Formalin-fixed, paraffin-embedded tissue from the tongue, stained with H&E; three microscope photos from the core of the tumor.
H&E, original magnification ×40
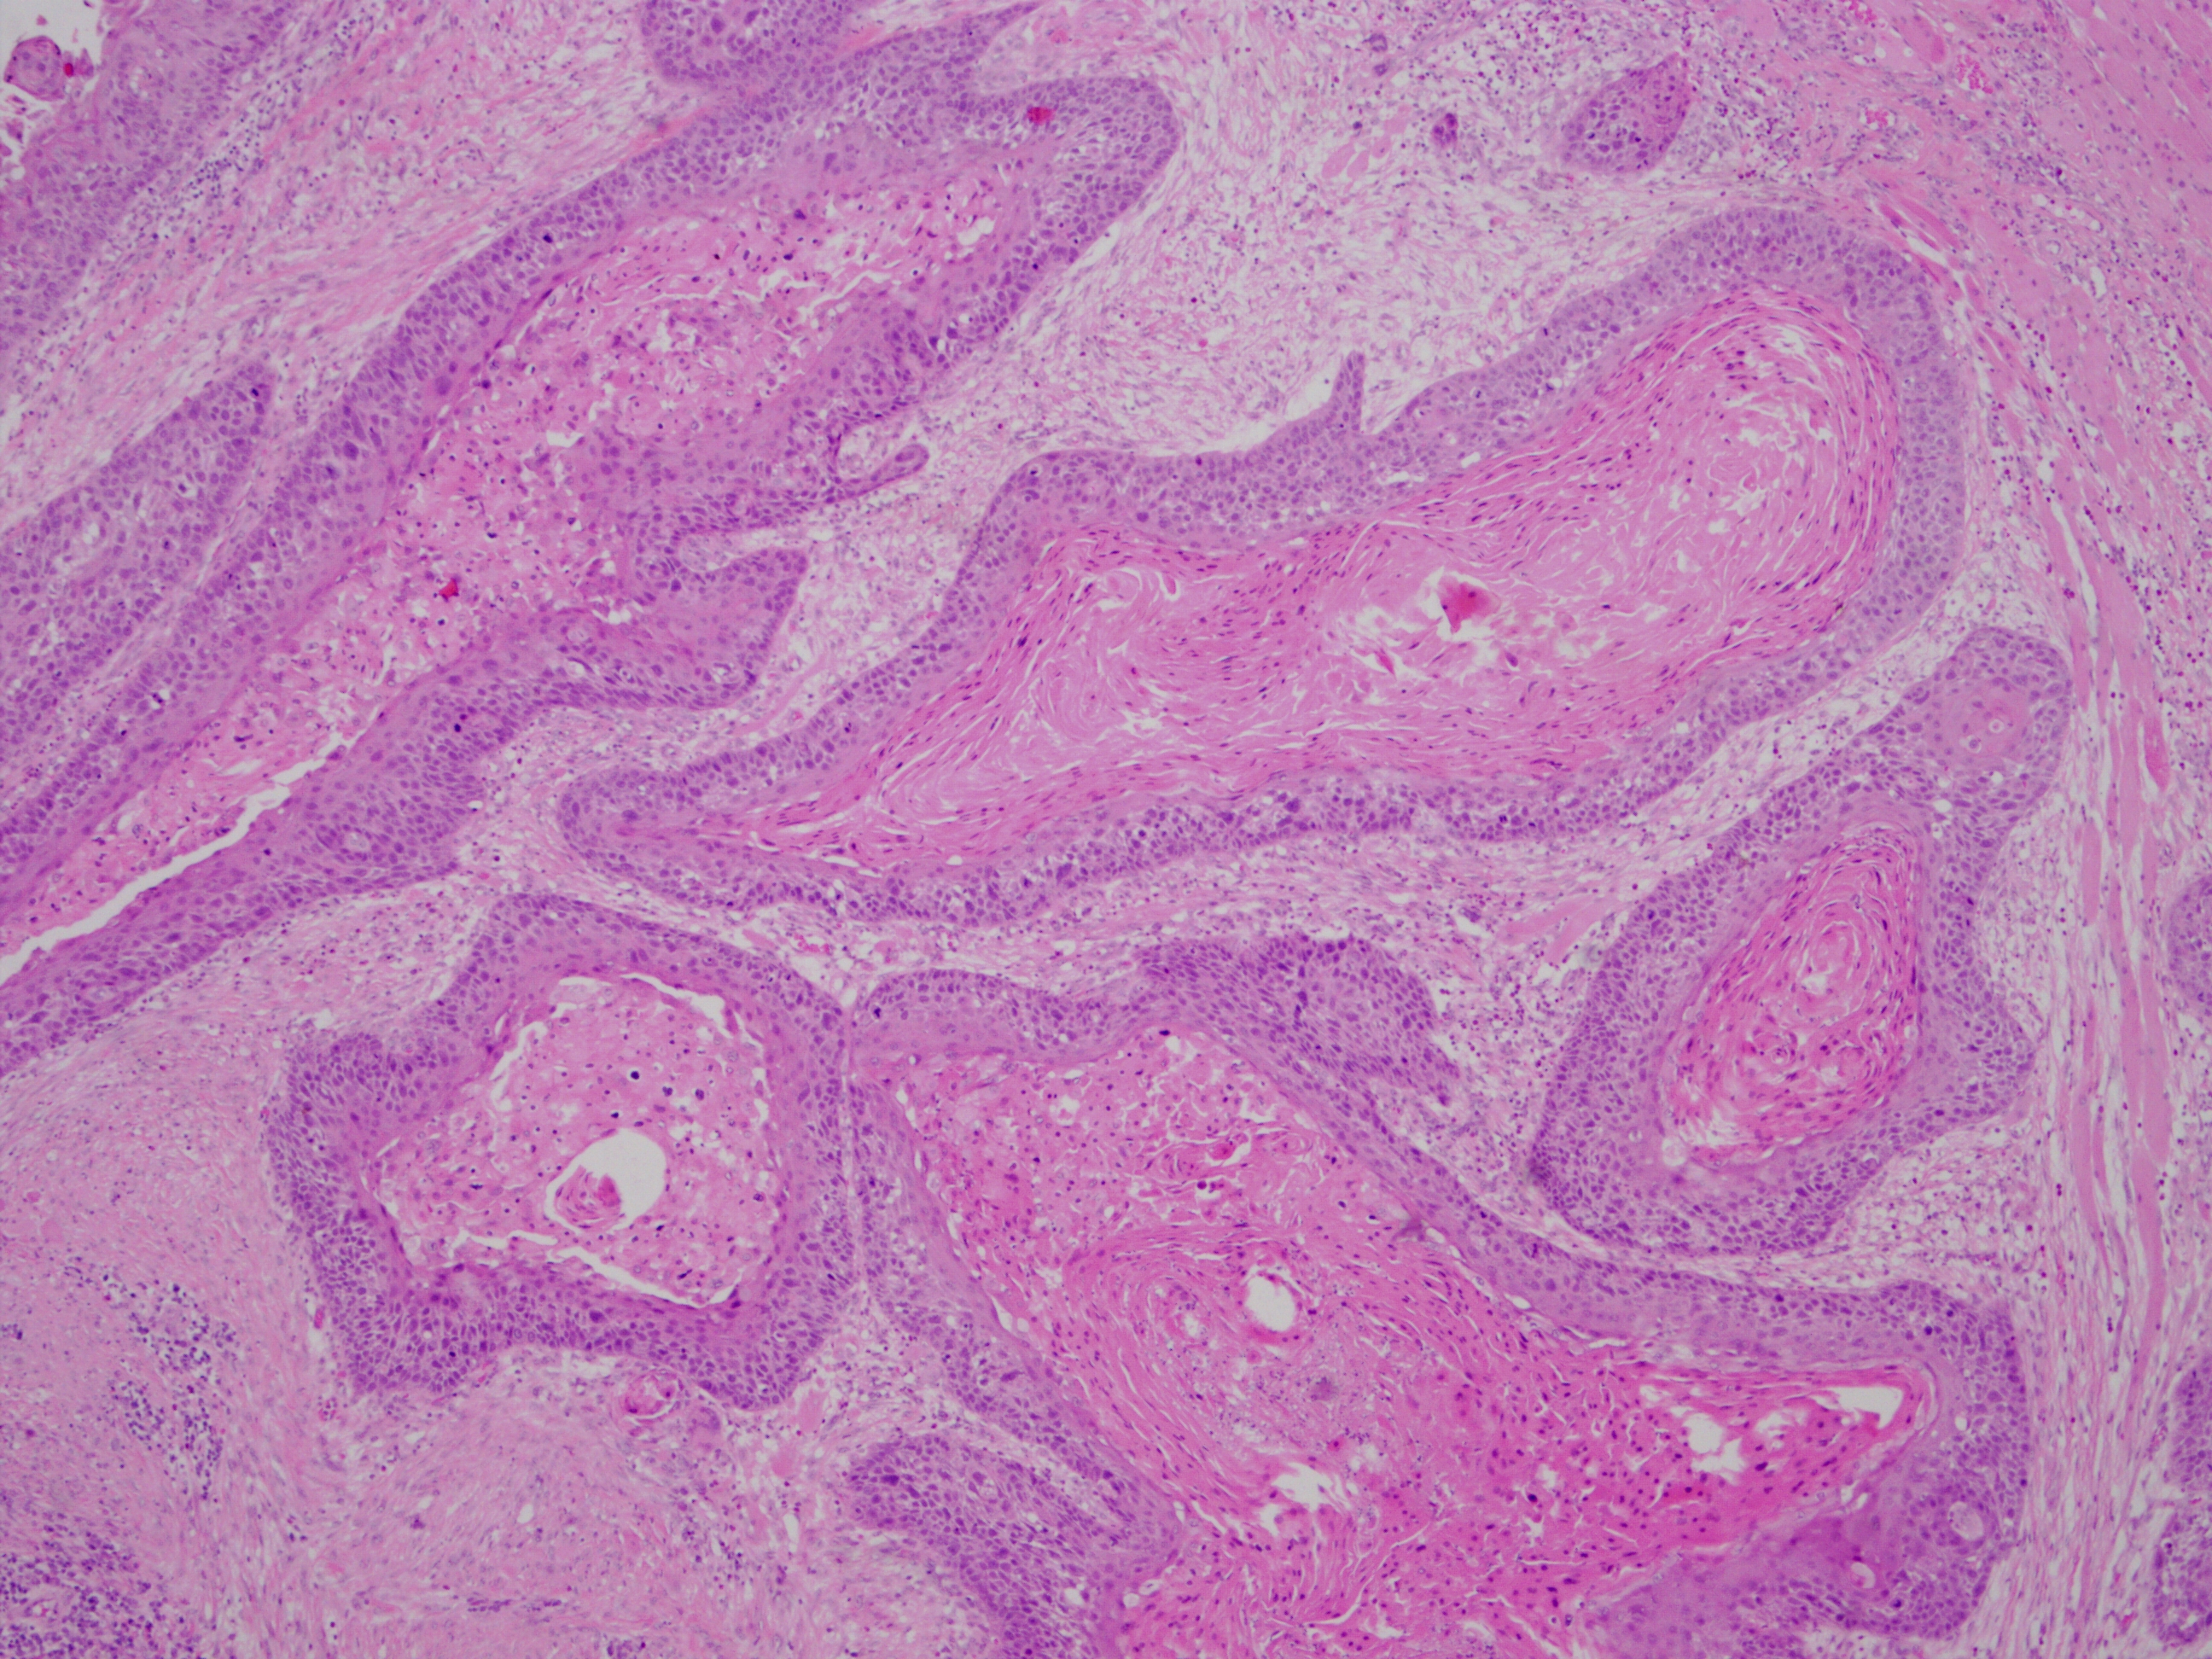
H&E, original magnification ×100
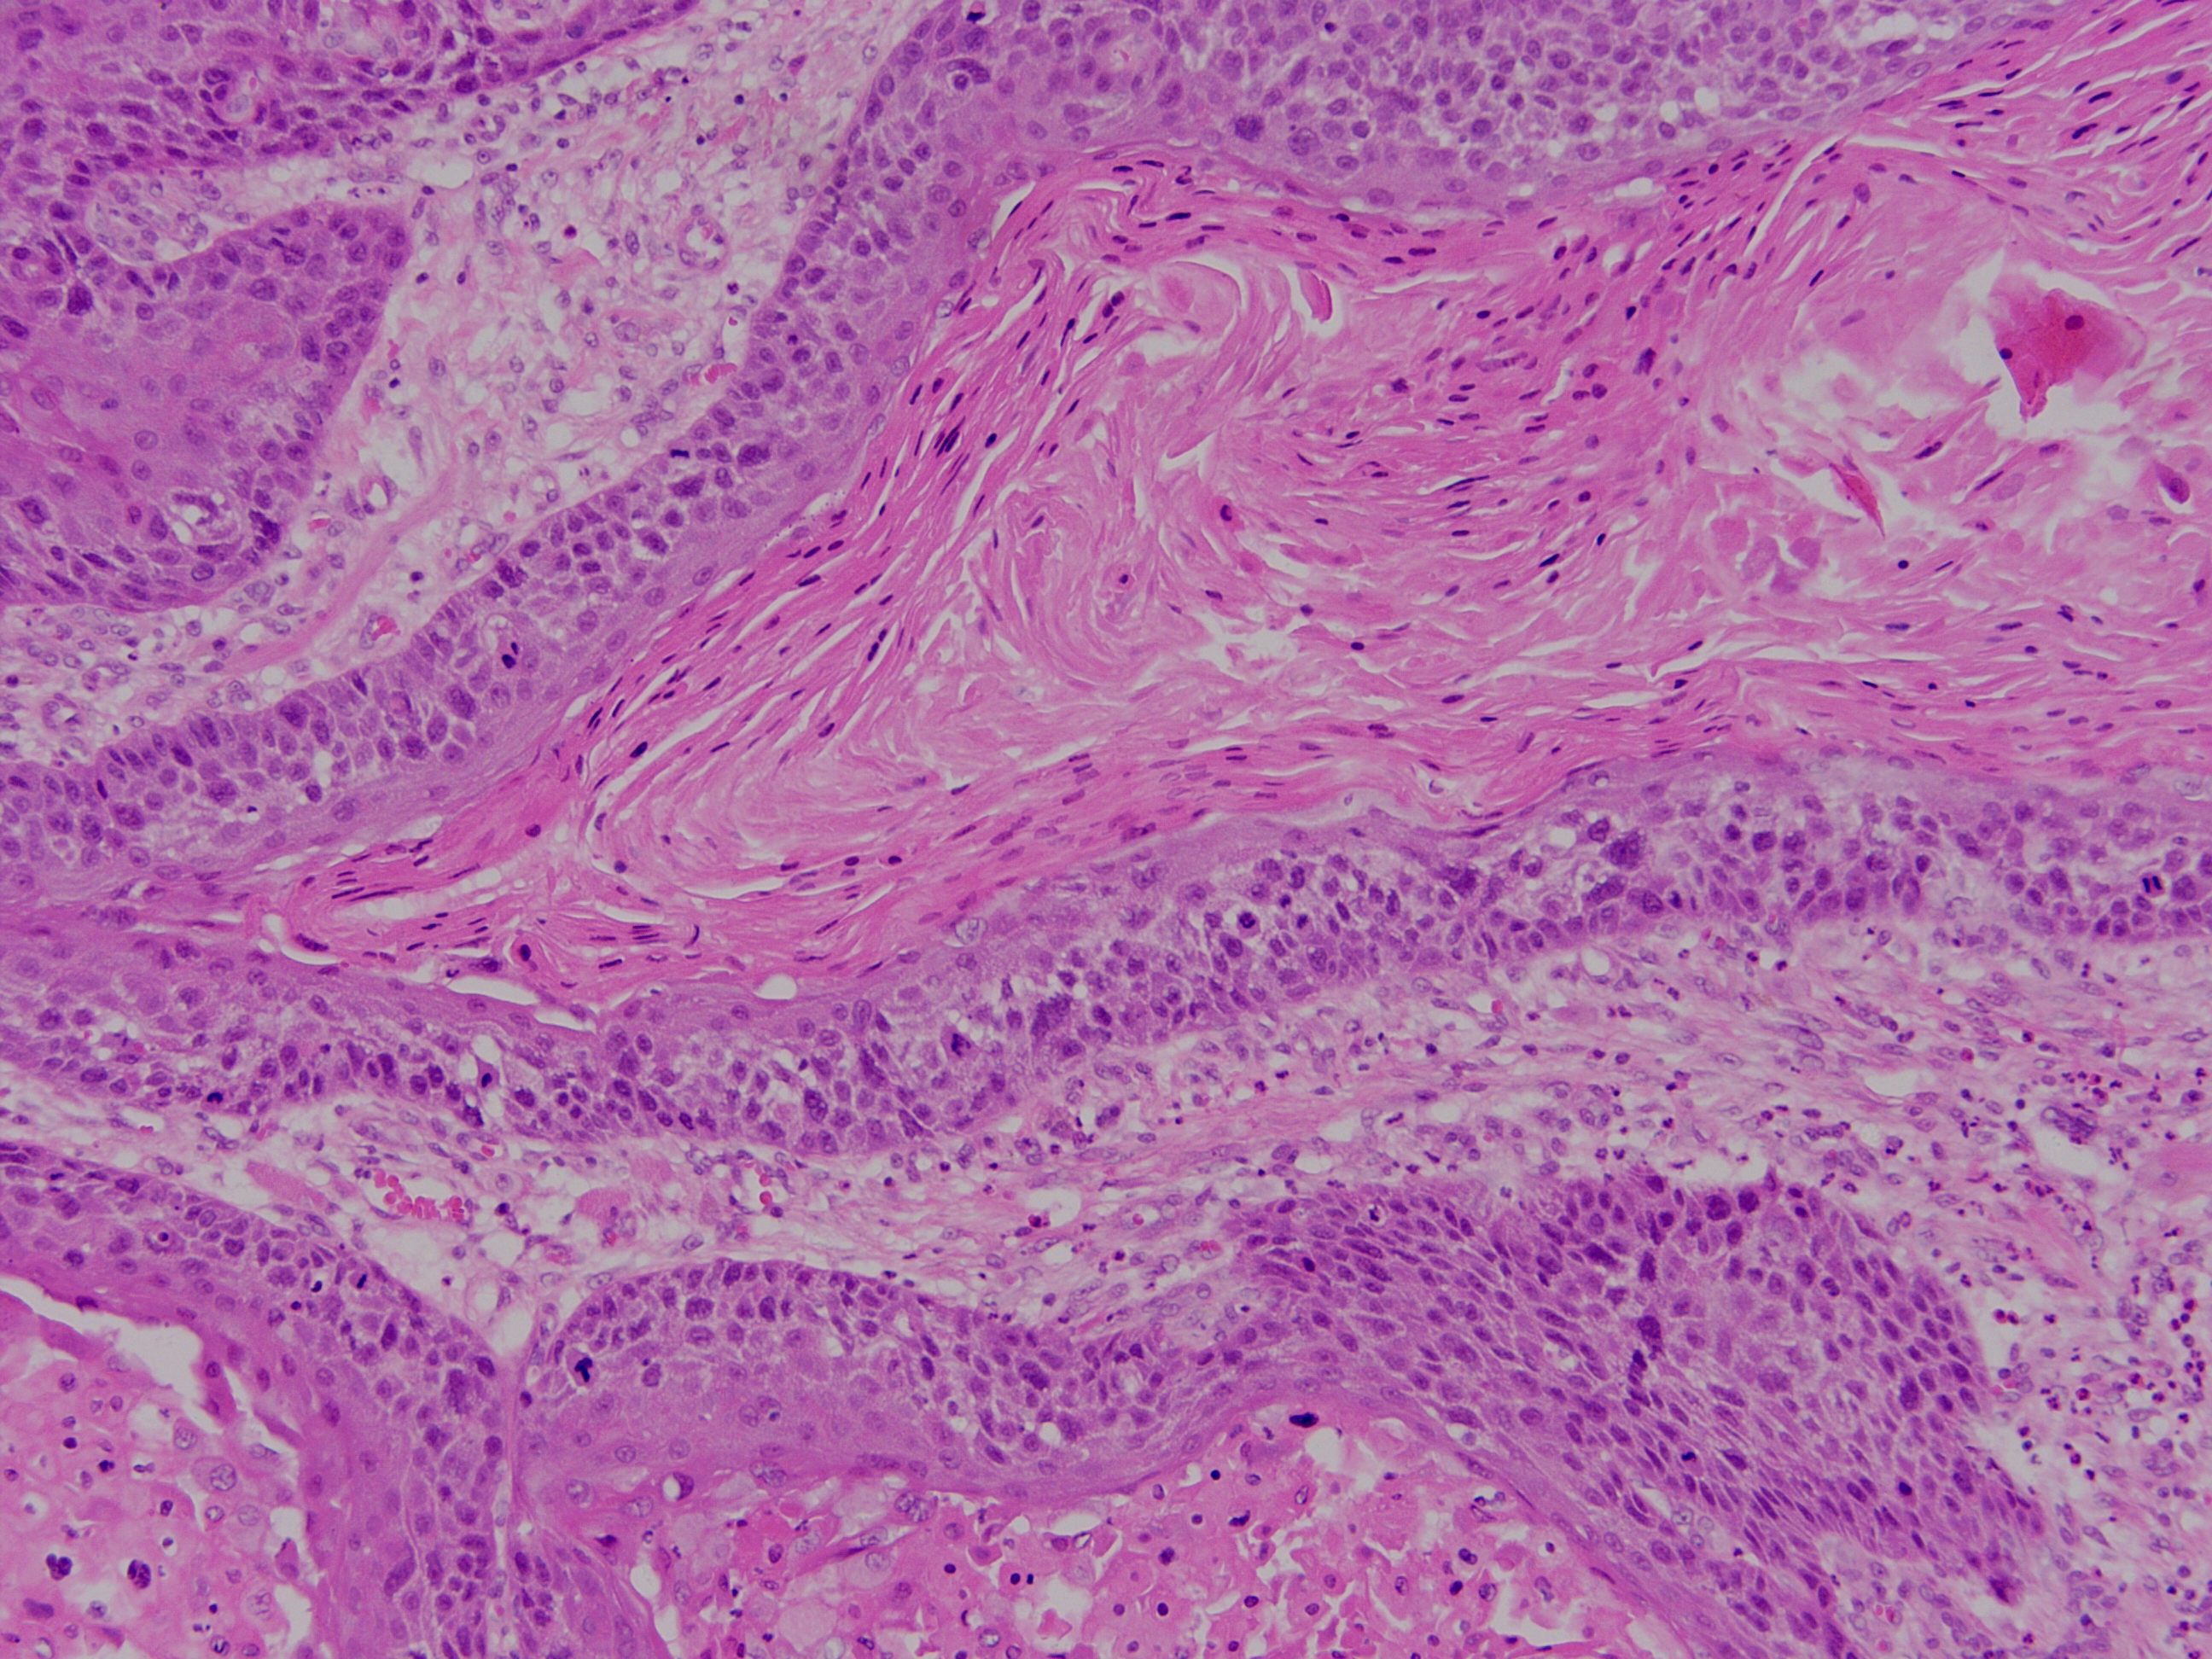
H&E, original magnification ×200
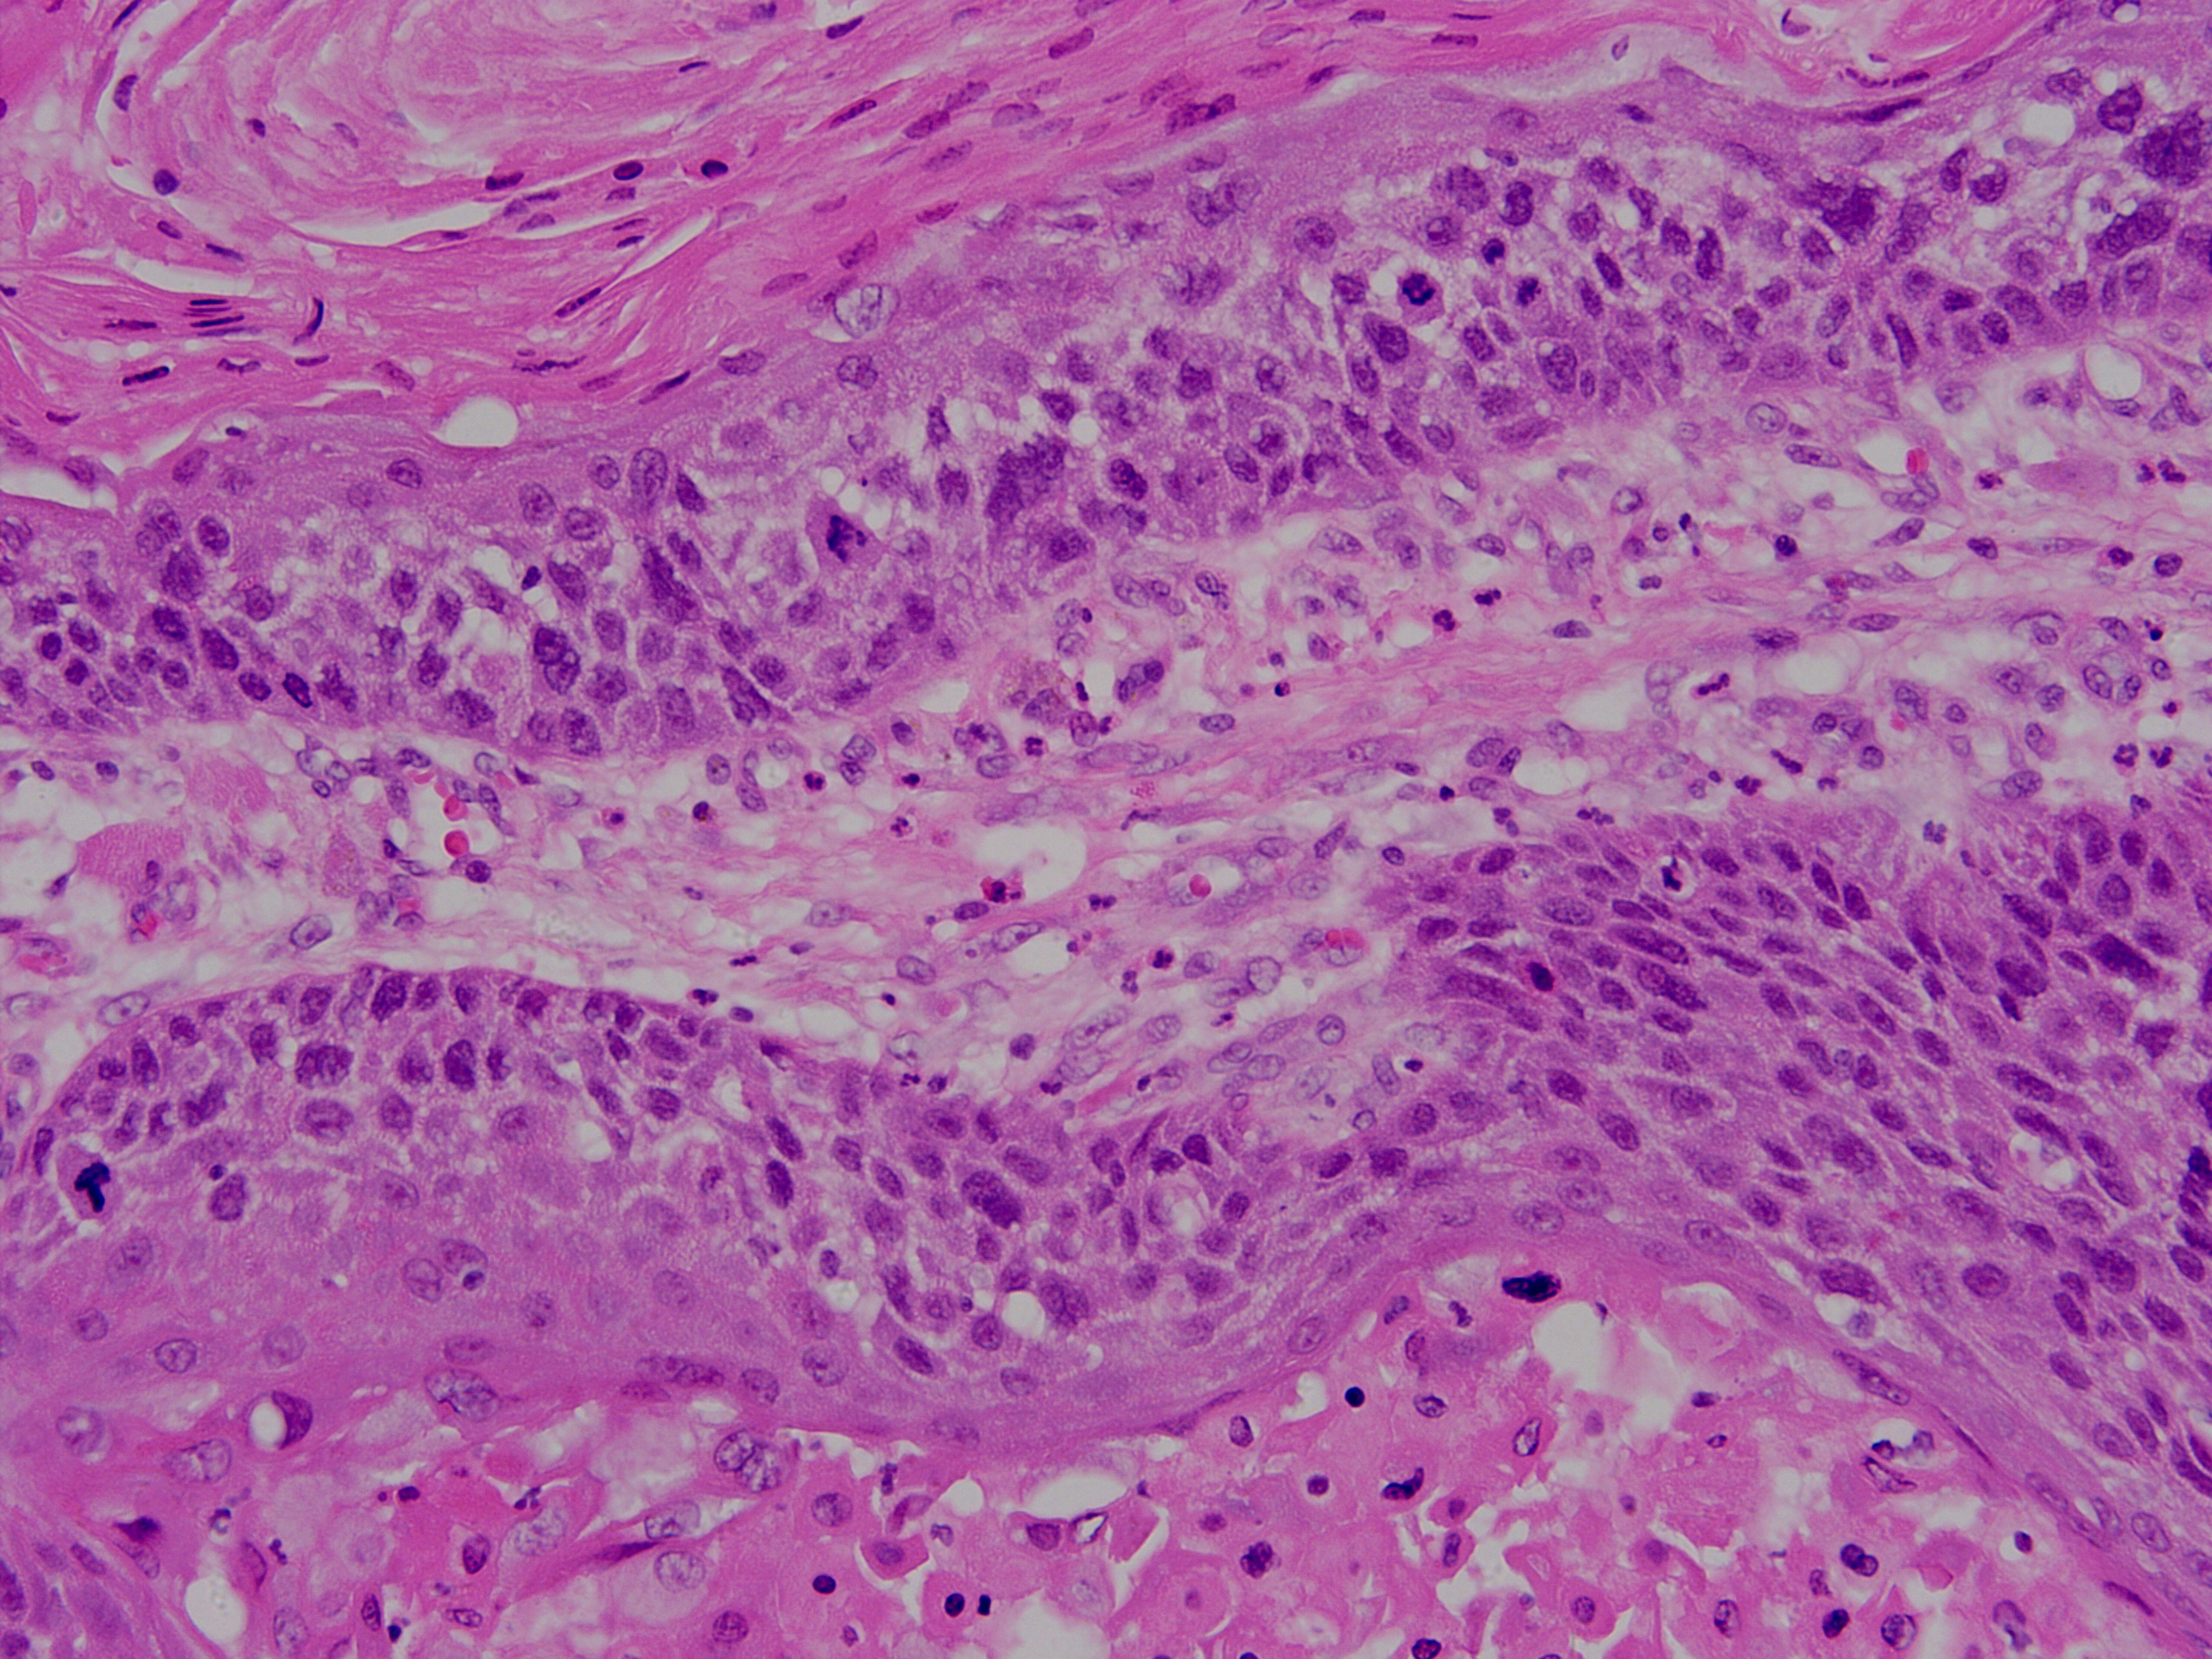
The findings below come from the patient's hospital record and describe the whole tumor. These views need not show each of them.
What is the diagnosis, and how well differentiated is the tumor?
Squamous cell carcinoma (SCC), moderately differentiated.
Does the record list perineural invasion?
No.
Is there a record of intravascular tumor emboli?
No, none was recorded.
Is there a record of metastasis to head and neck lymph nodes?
No.
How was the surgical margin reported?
Clear of tumor.